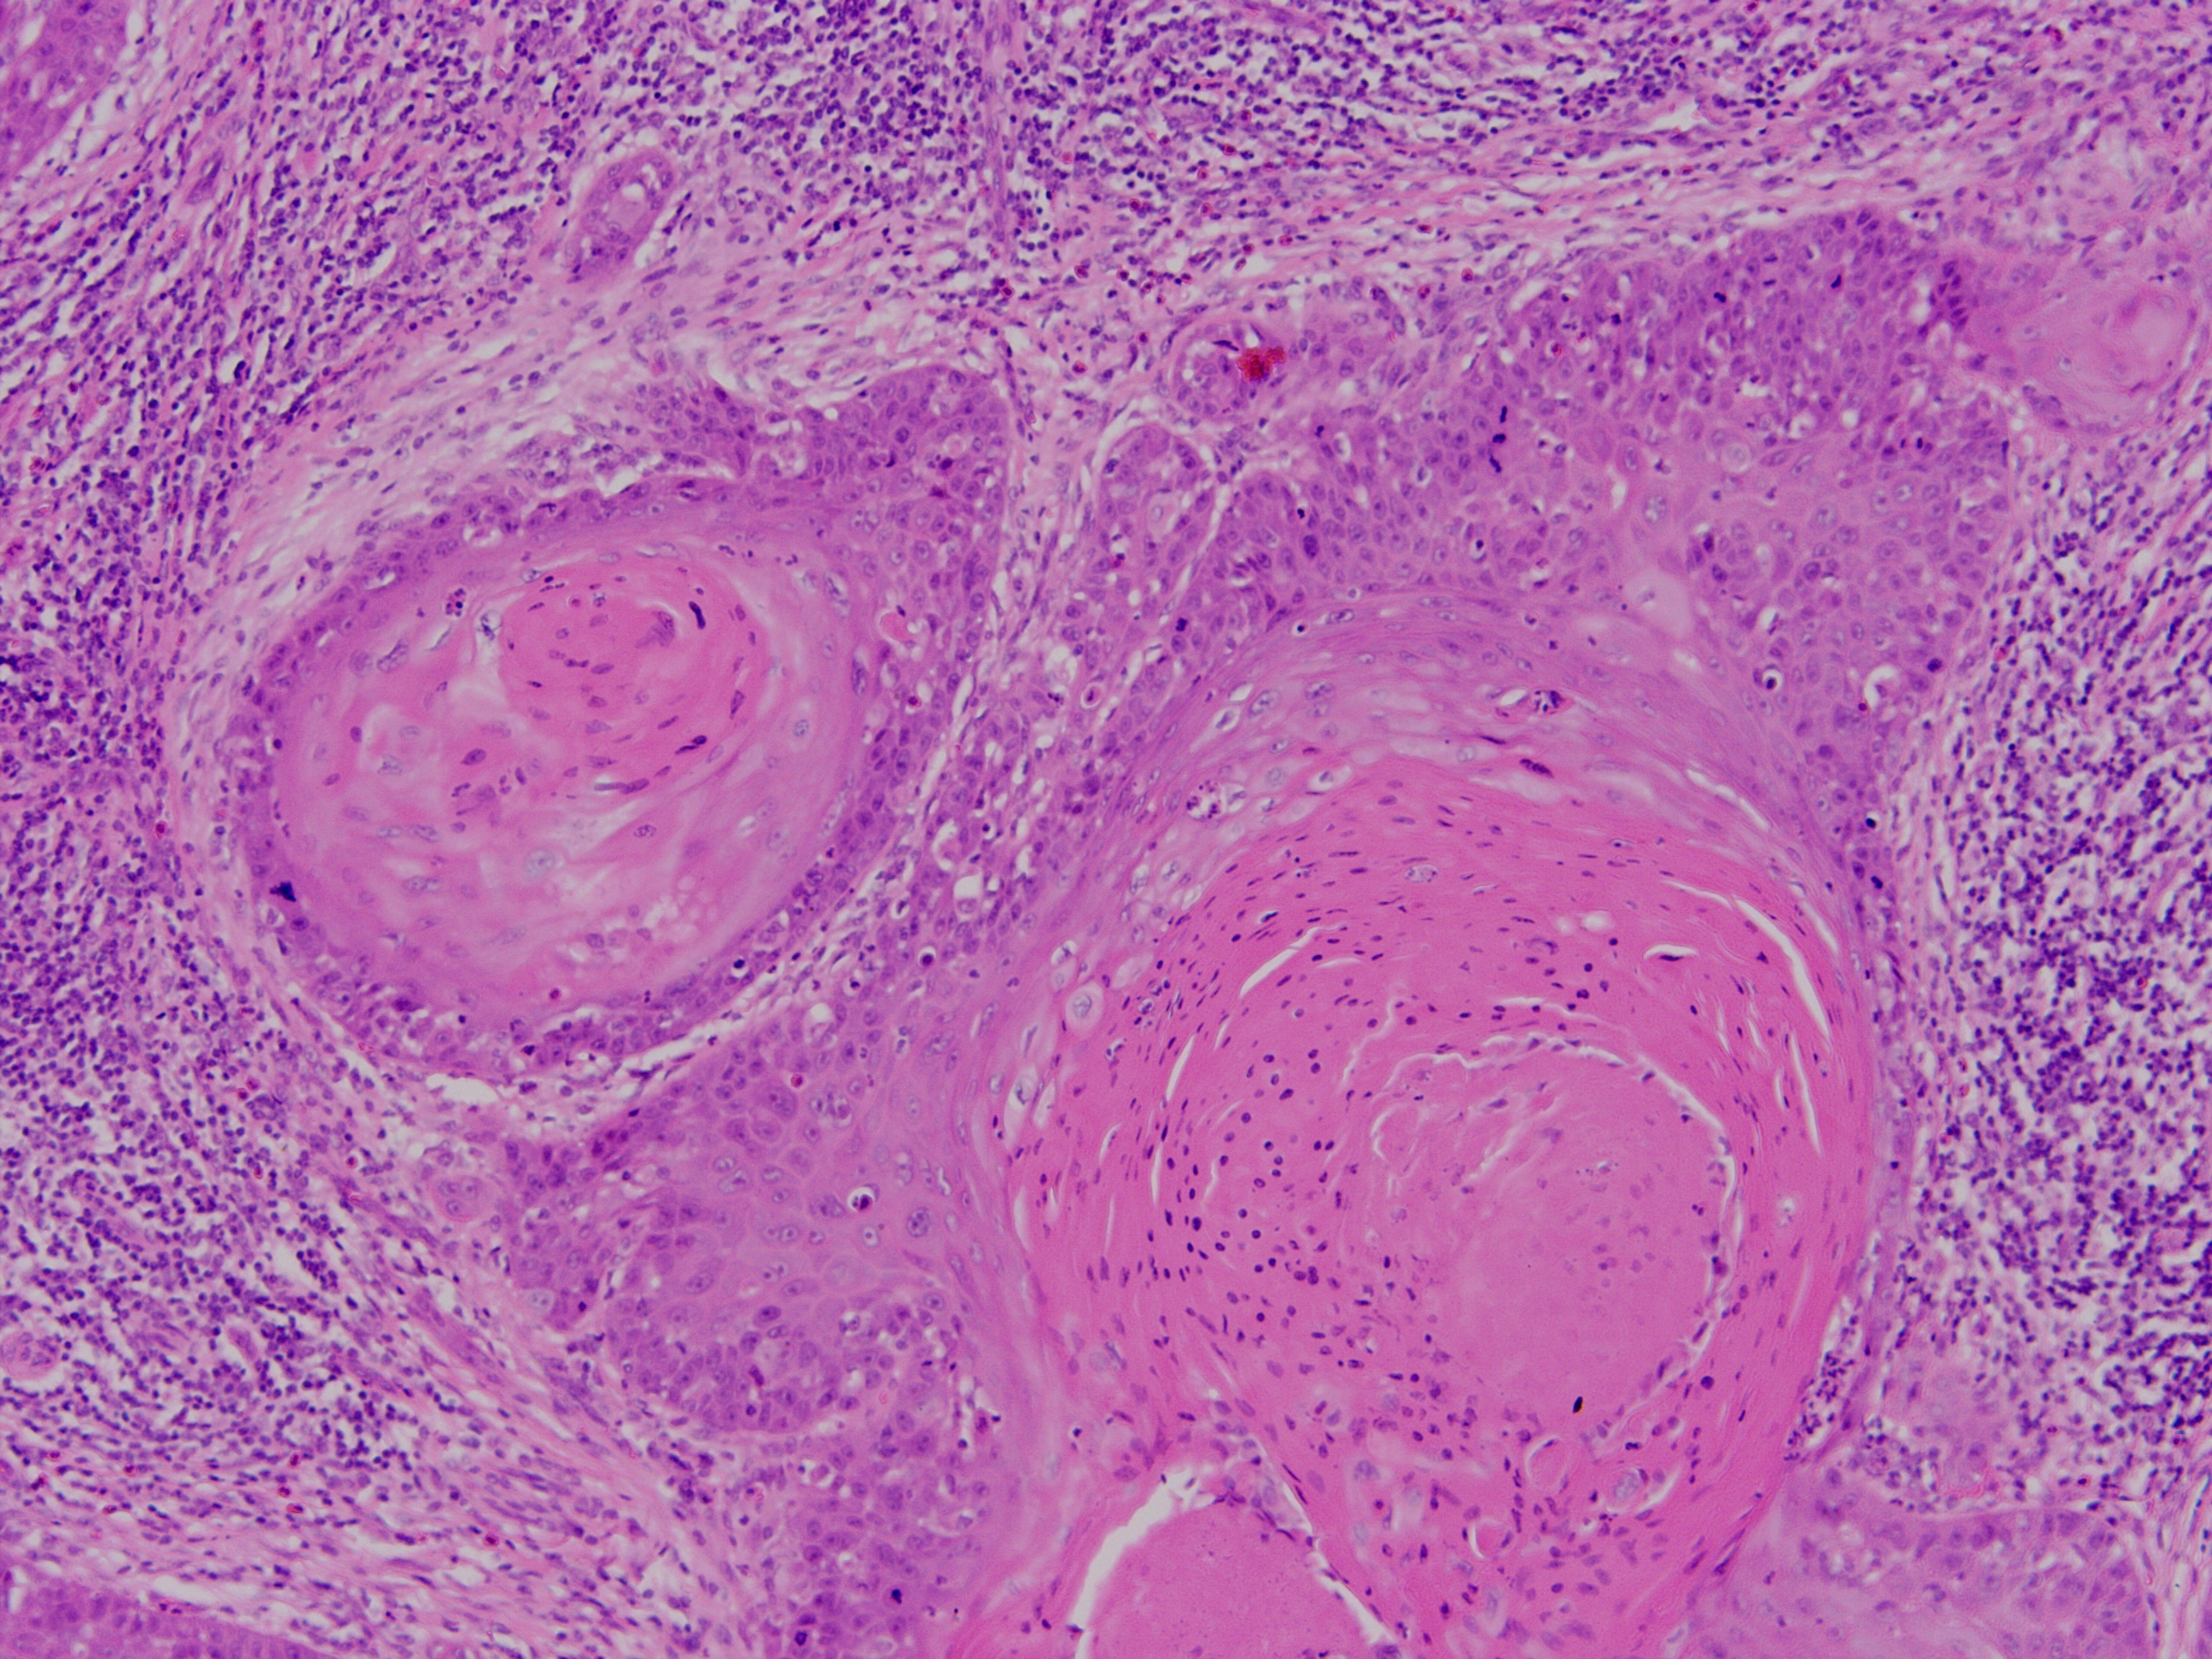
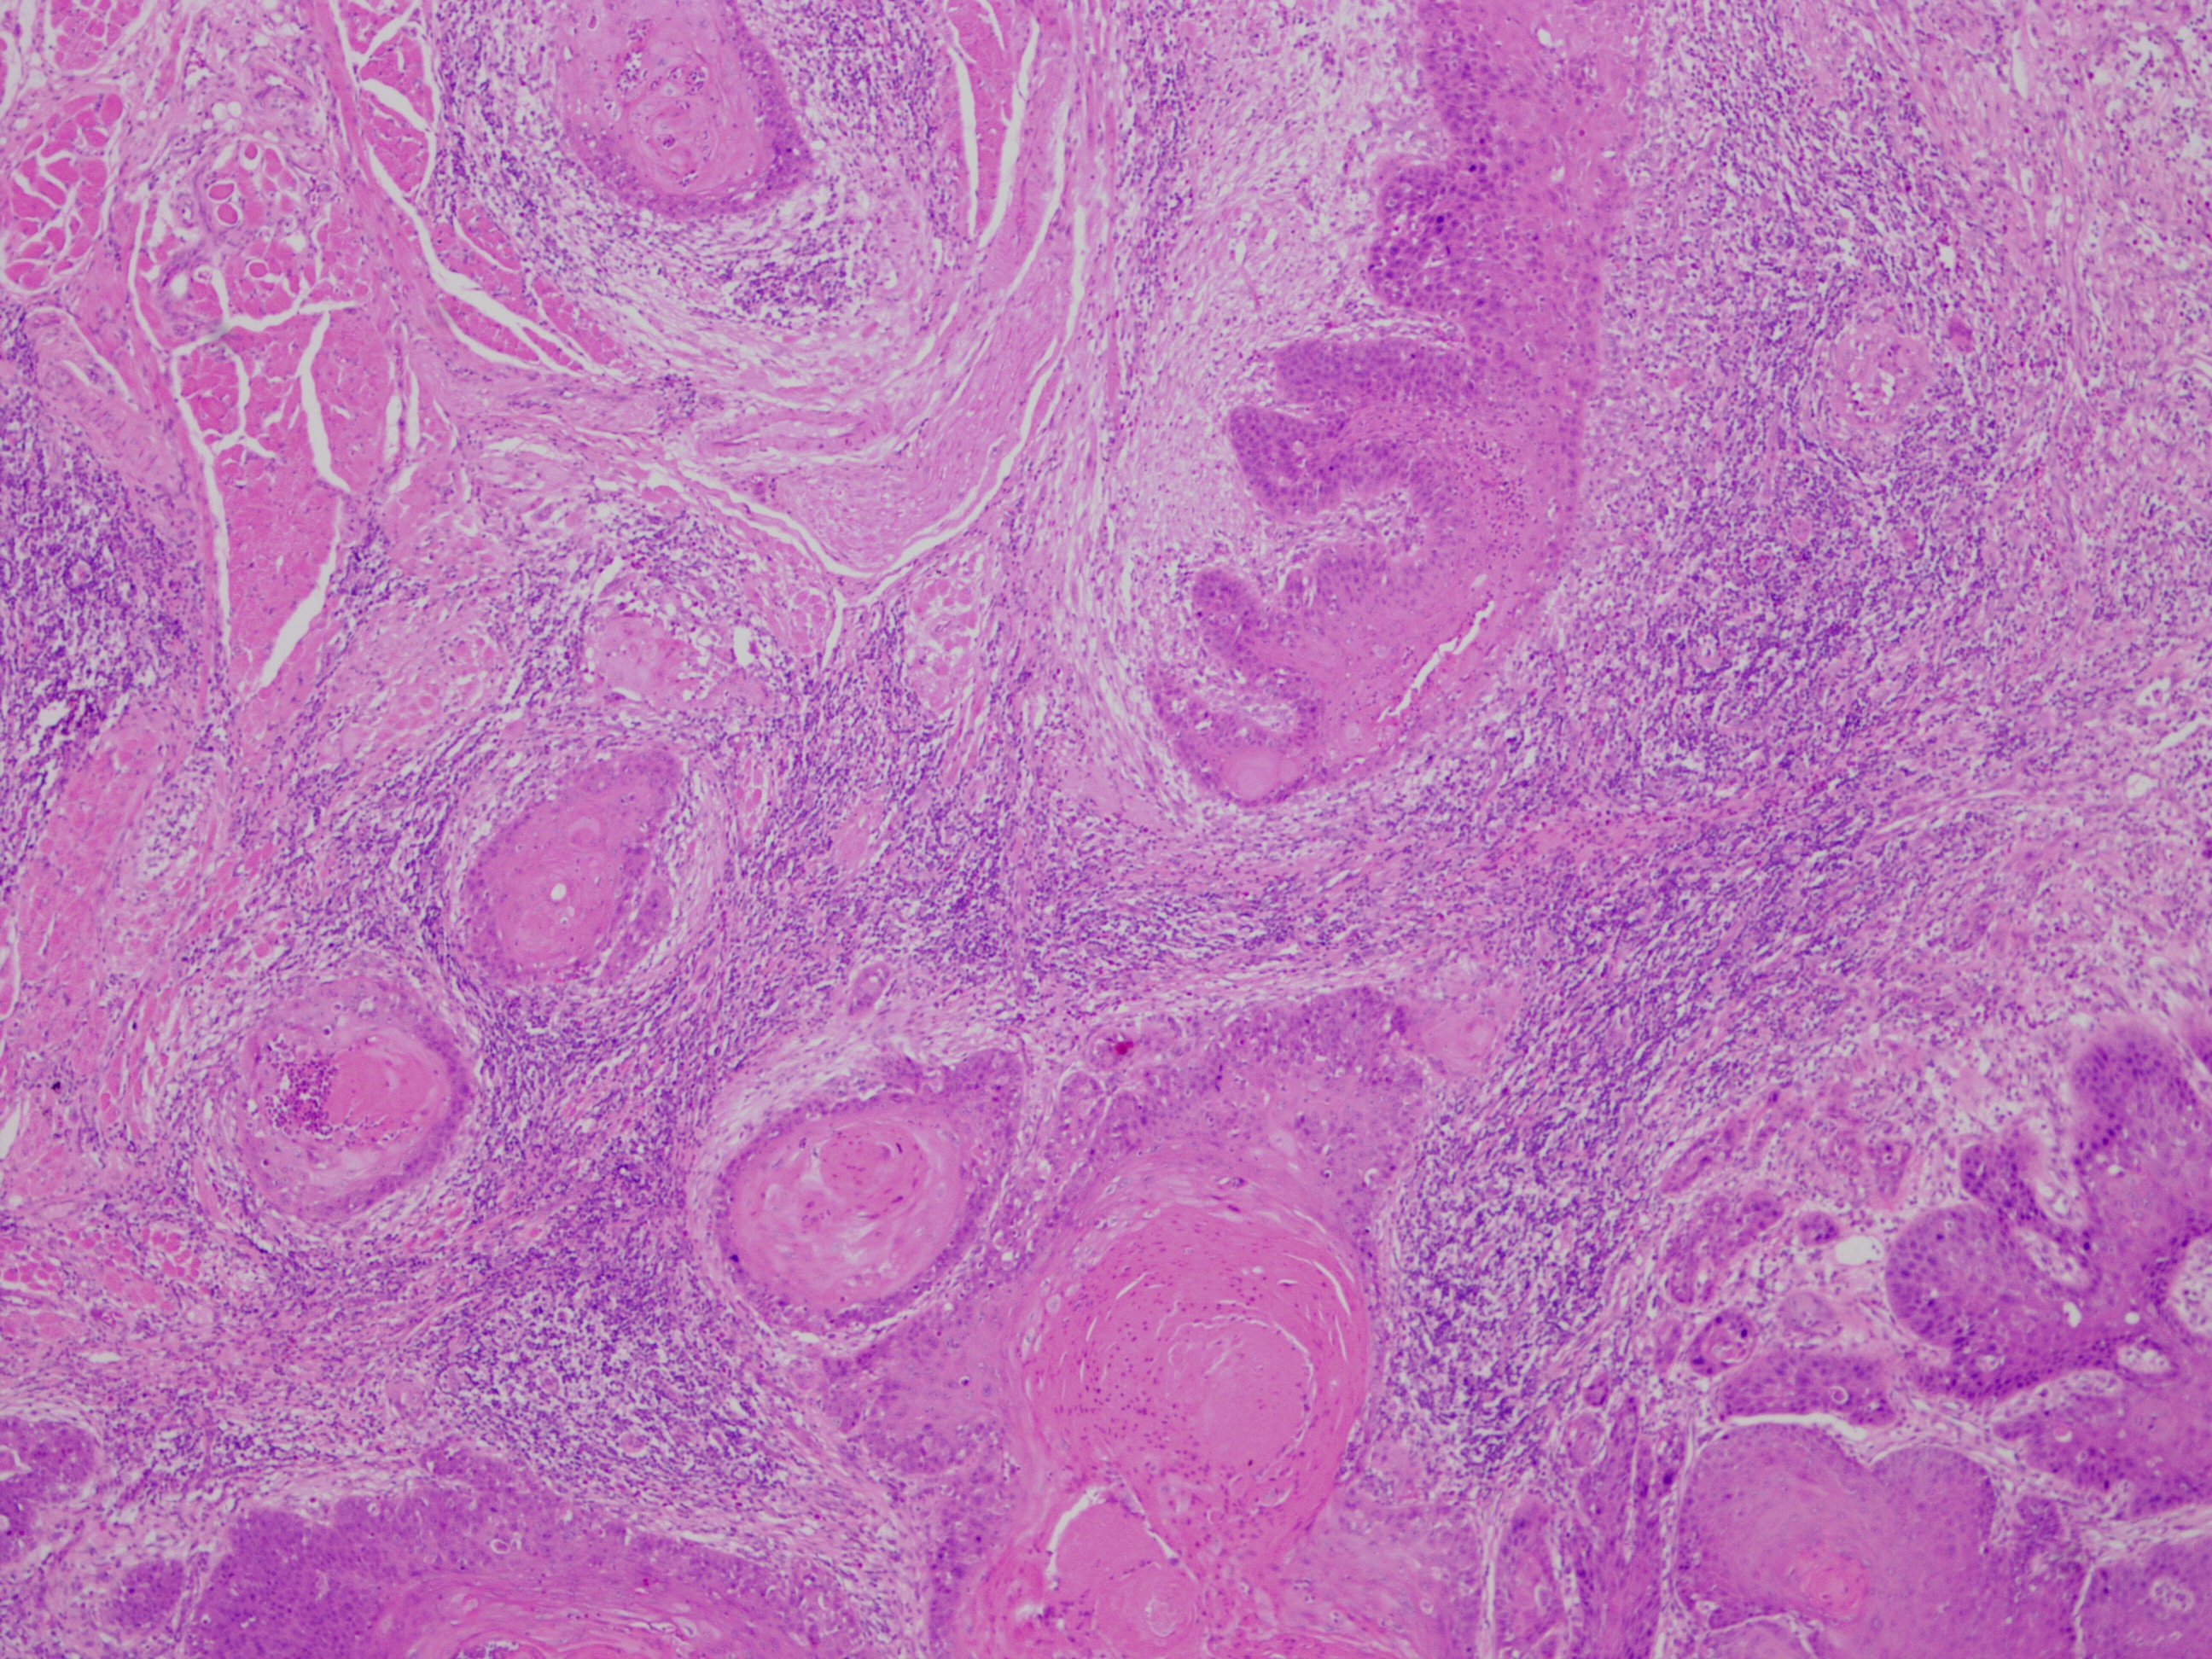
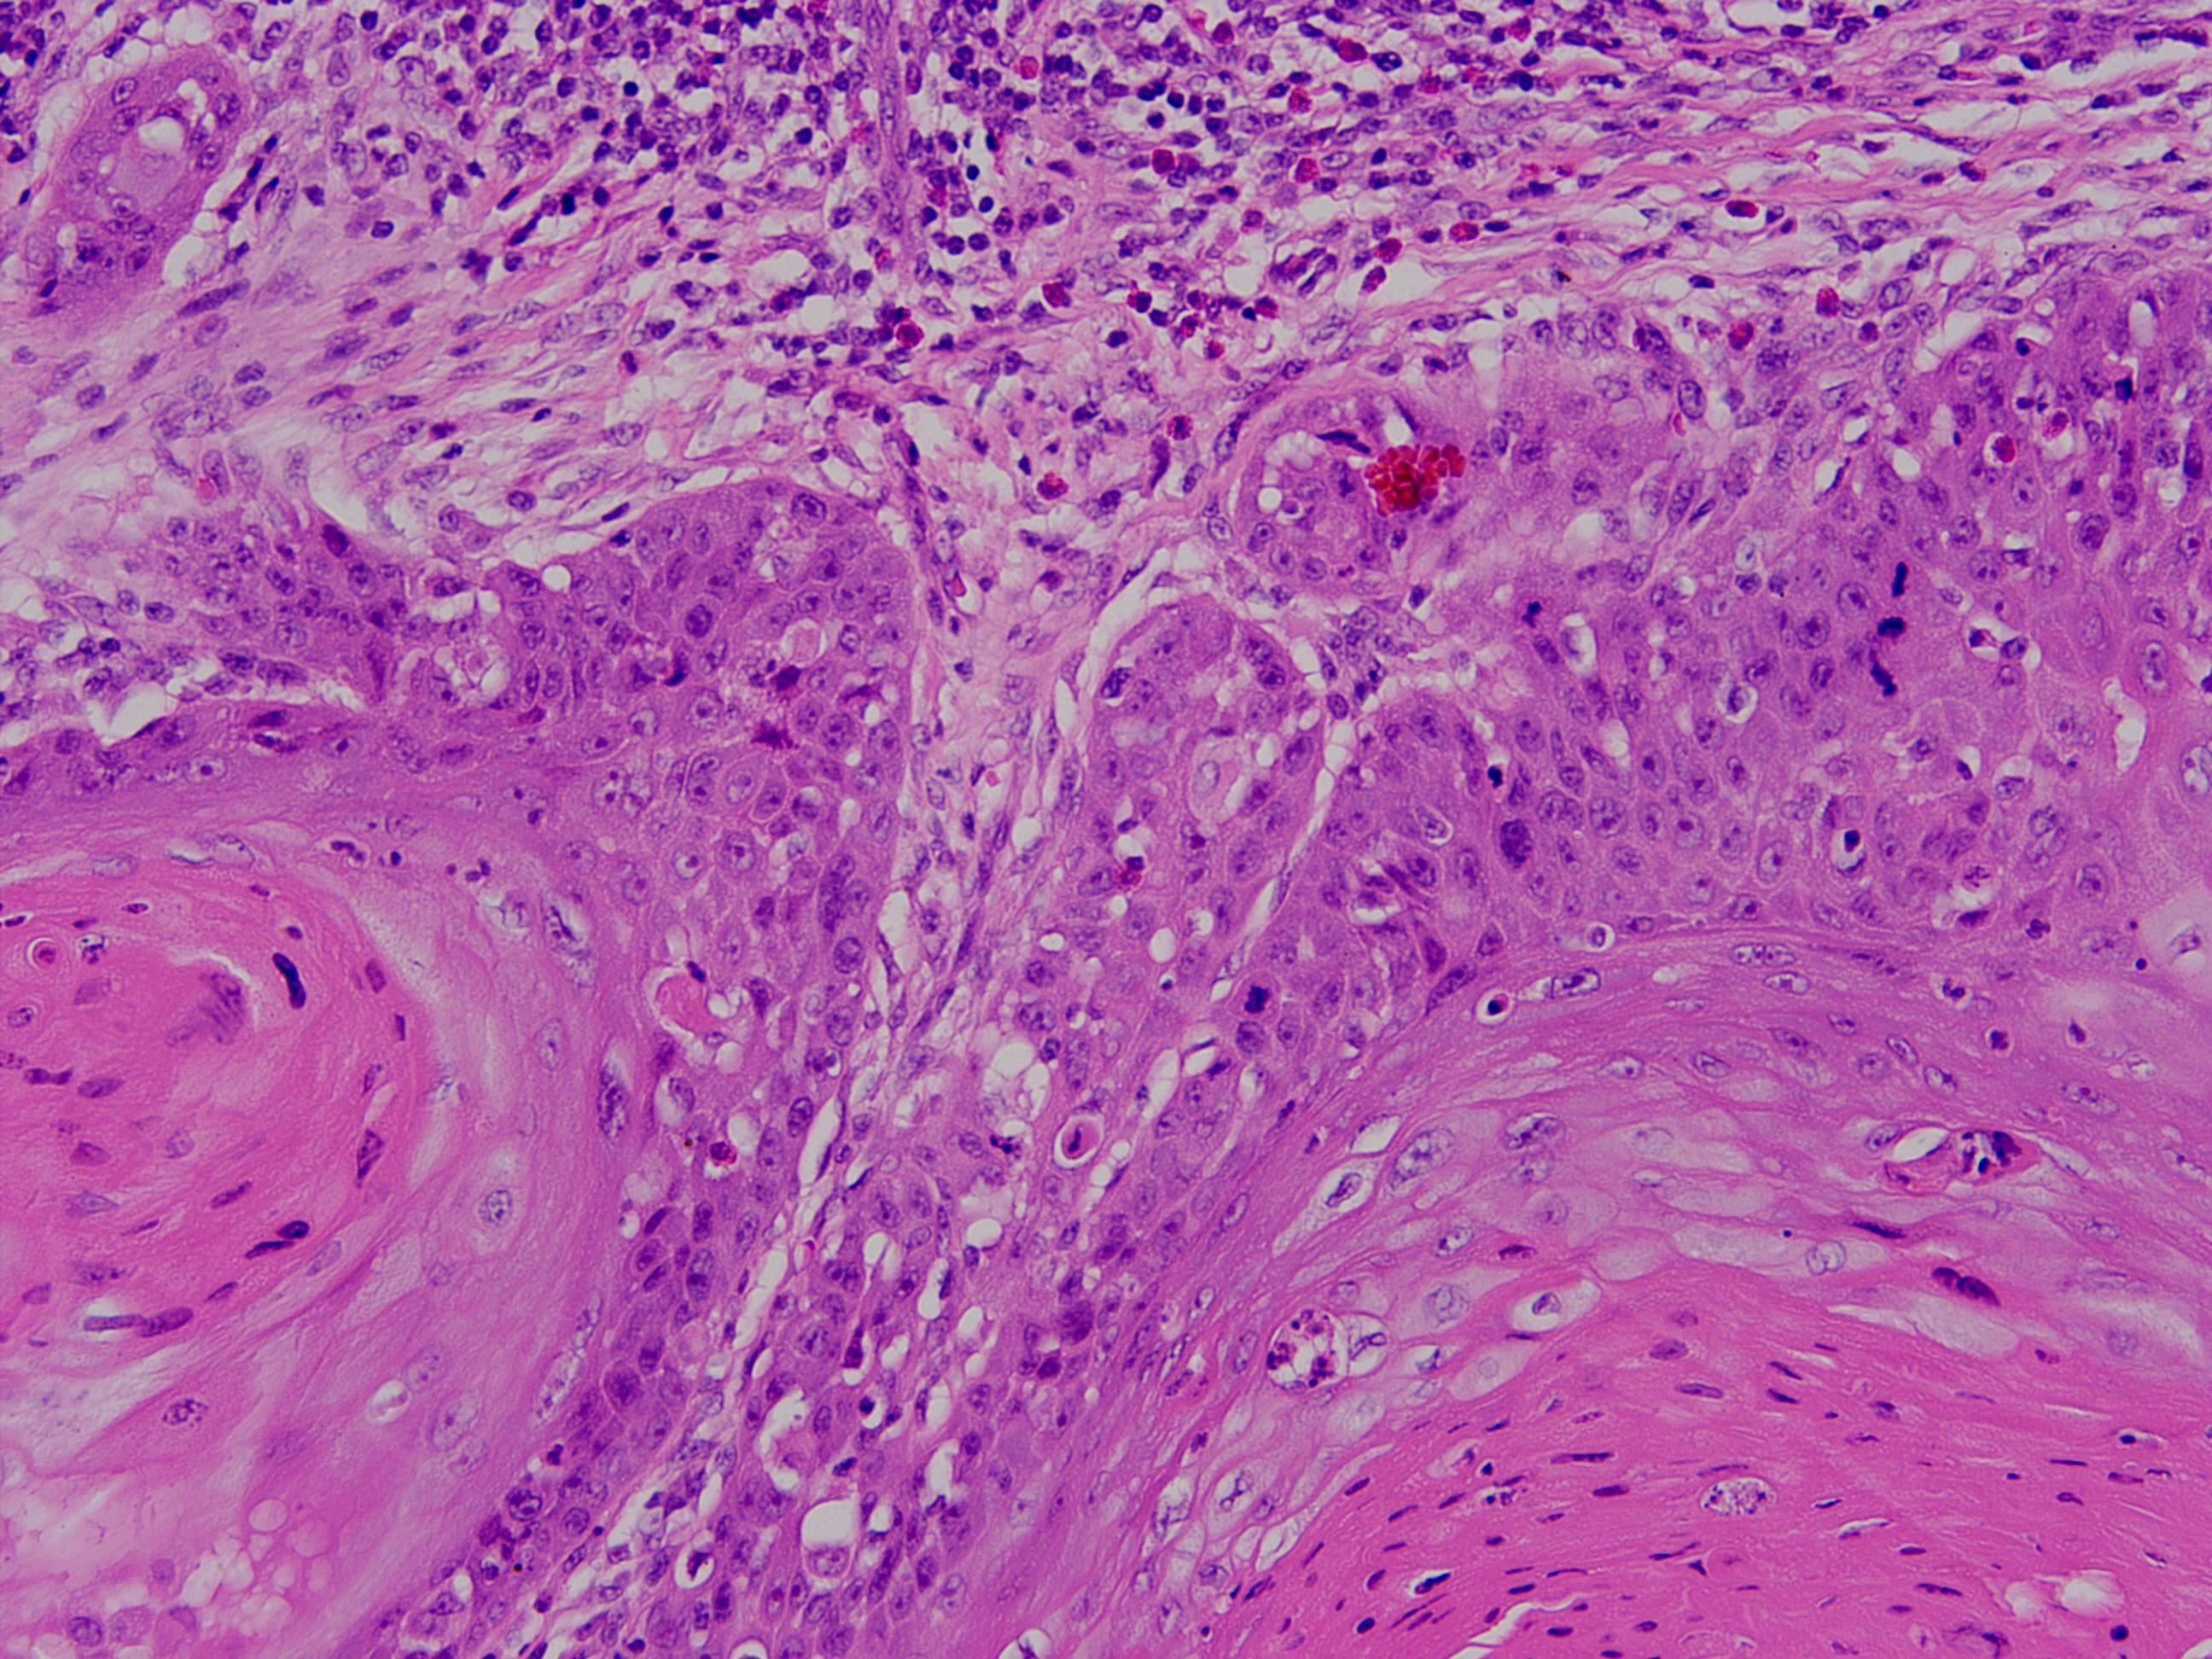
Three microscope photos at ×100, ×40 and ×200, in that order: a lesion removed from the tongue, stained with H&E, showing the tumor core.
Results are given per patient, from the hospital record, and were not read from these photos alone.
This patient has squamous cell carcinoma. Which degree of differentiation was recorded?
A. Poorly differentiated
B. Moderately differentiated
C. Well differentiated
Well differentiated (option C).
No evidence of vascular invasion, perineural invasion or regional lymph node metastasis is recorded. The resection margin was negative.